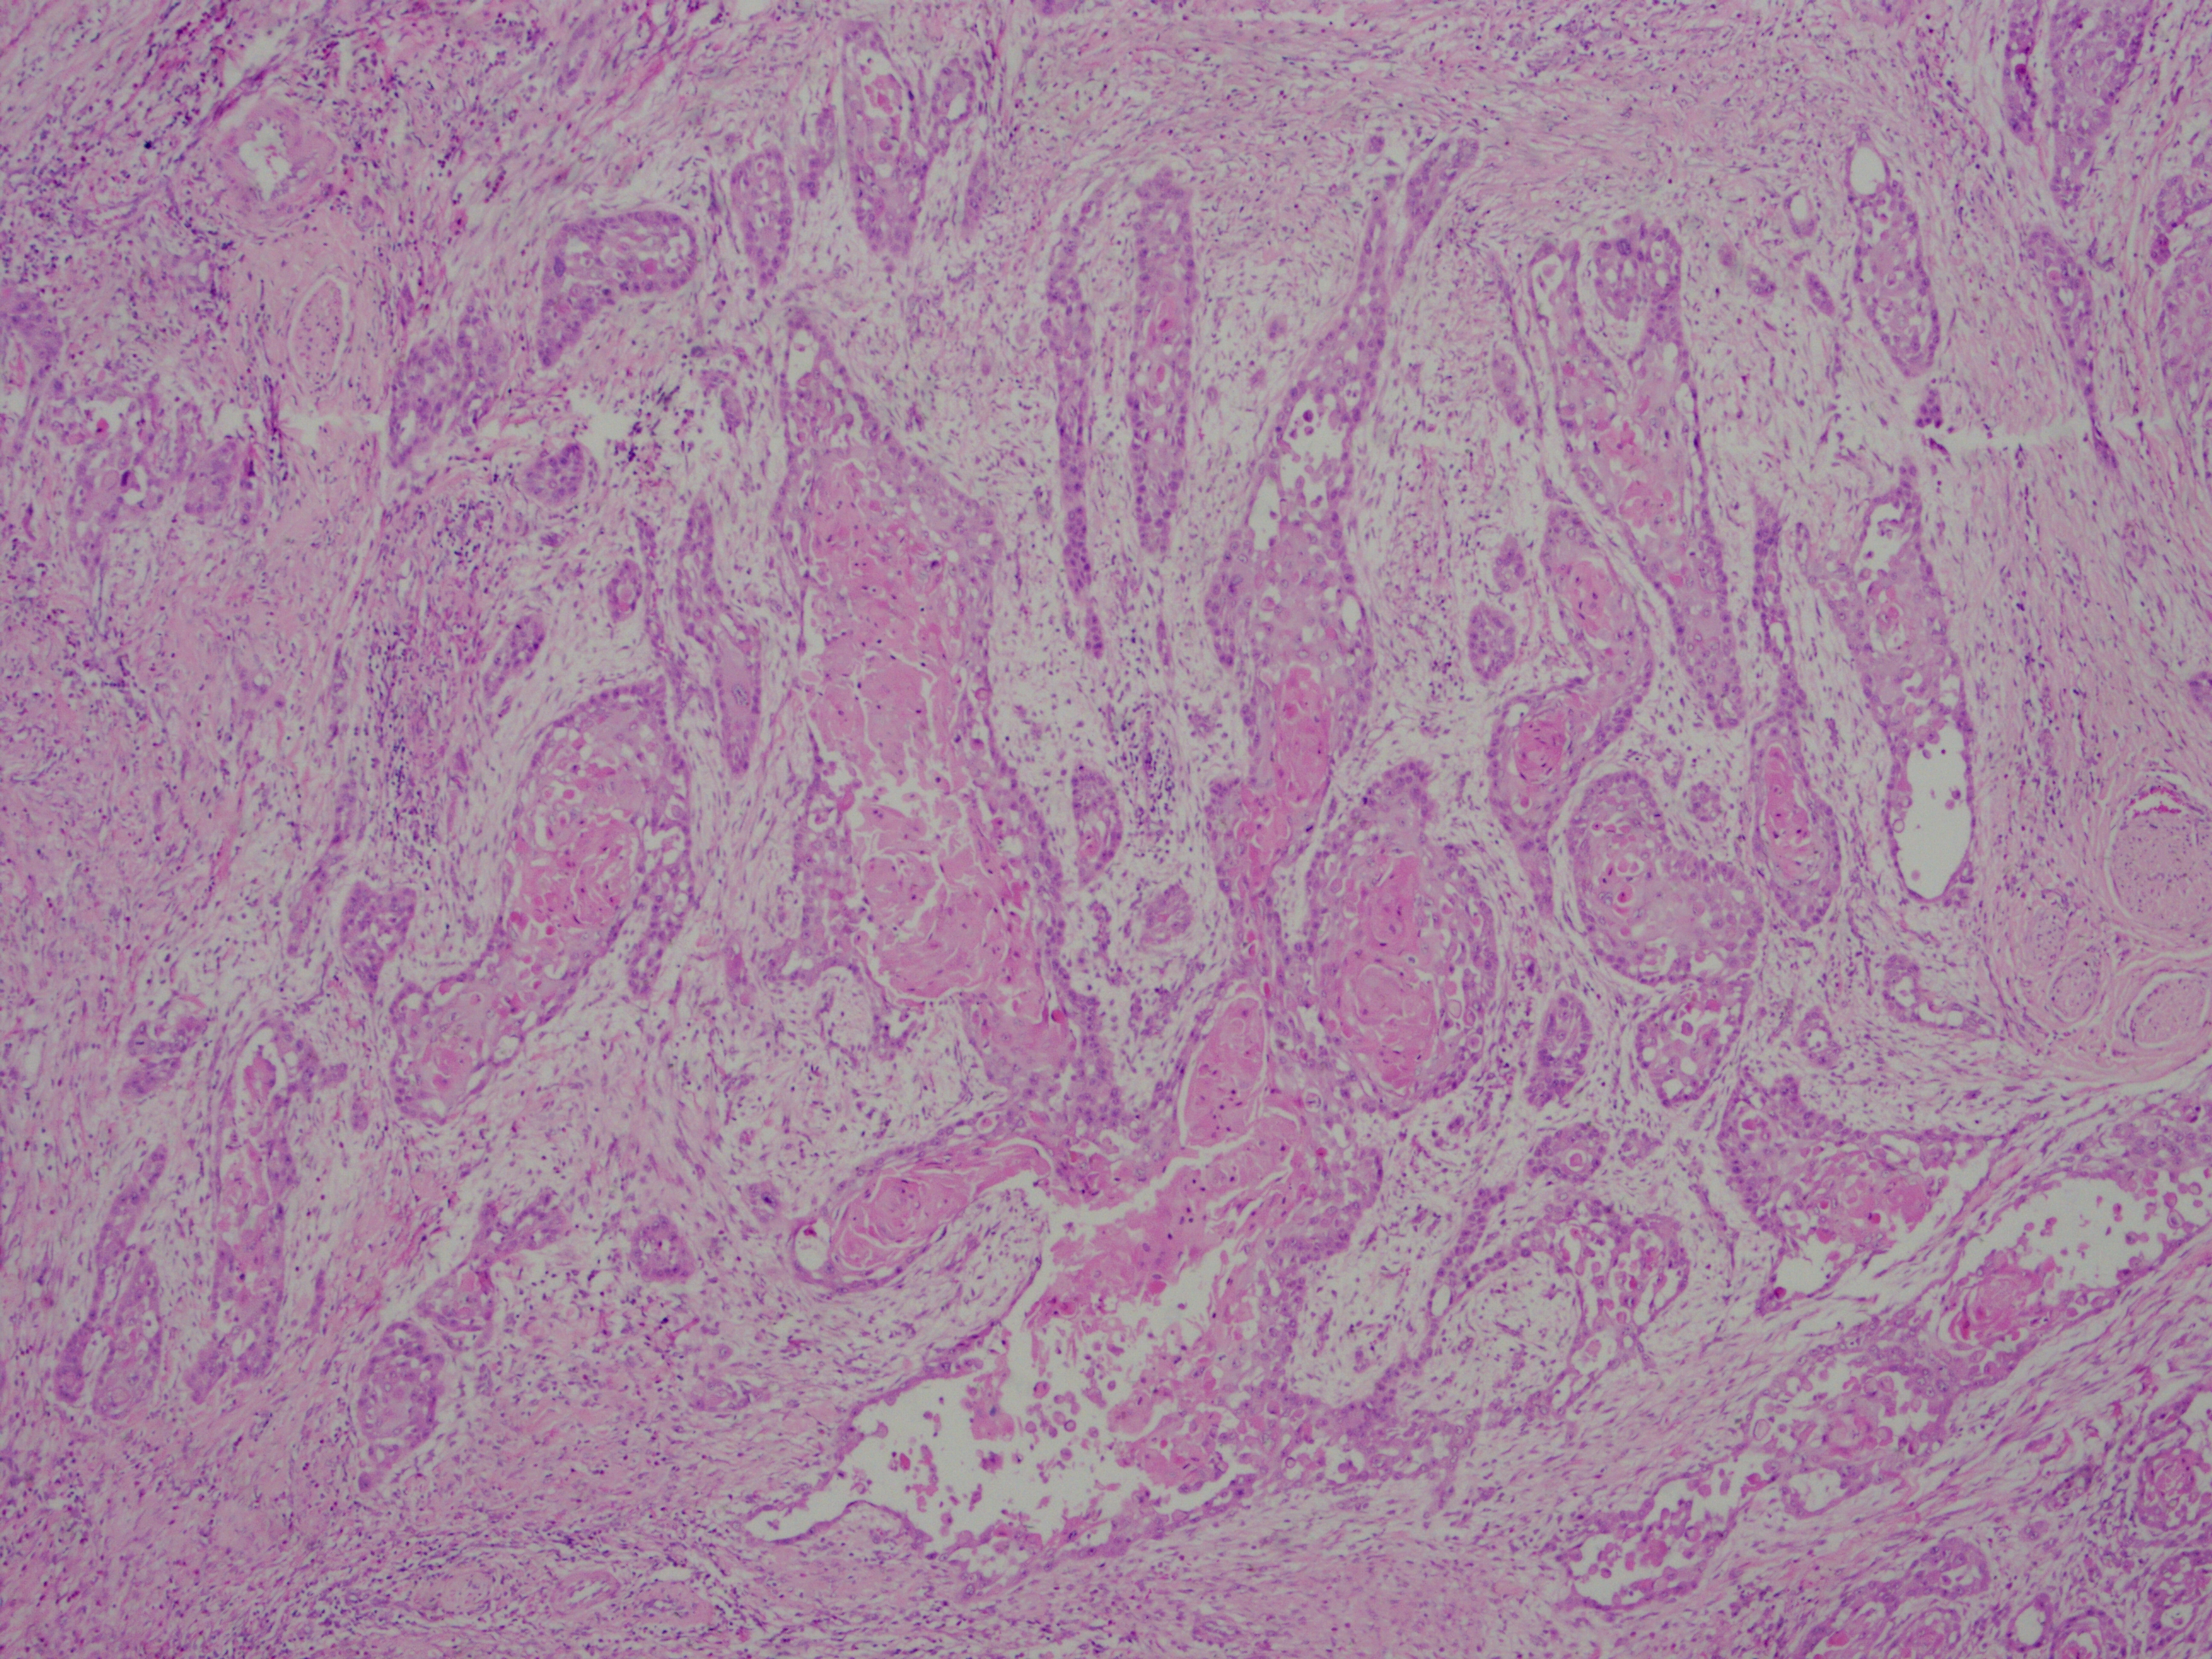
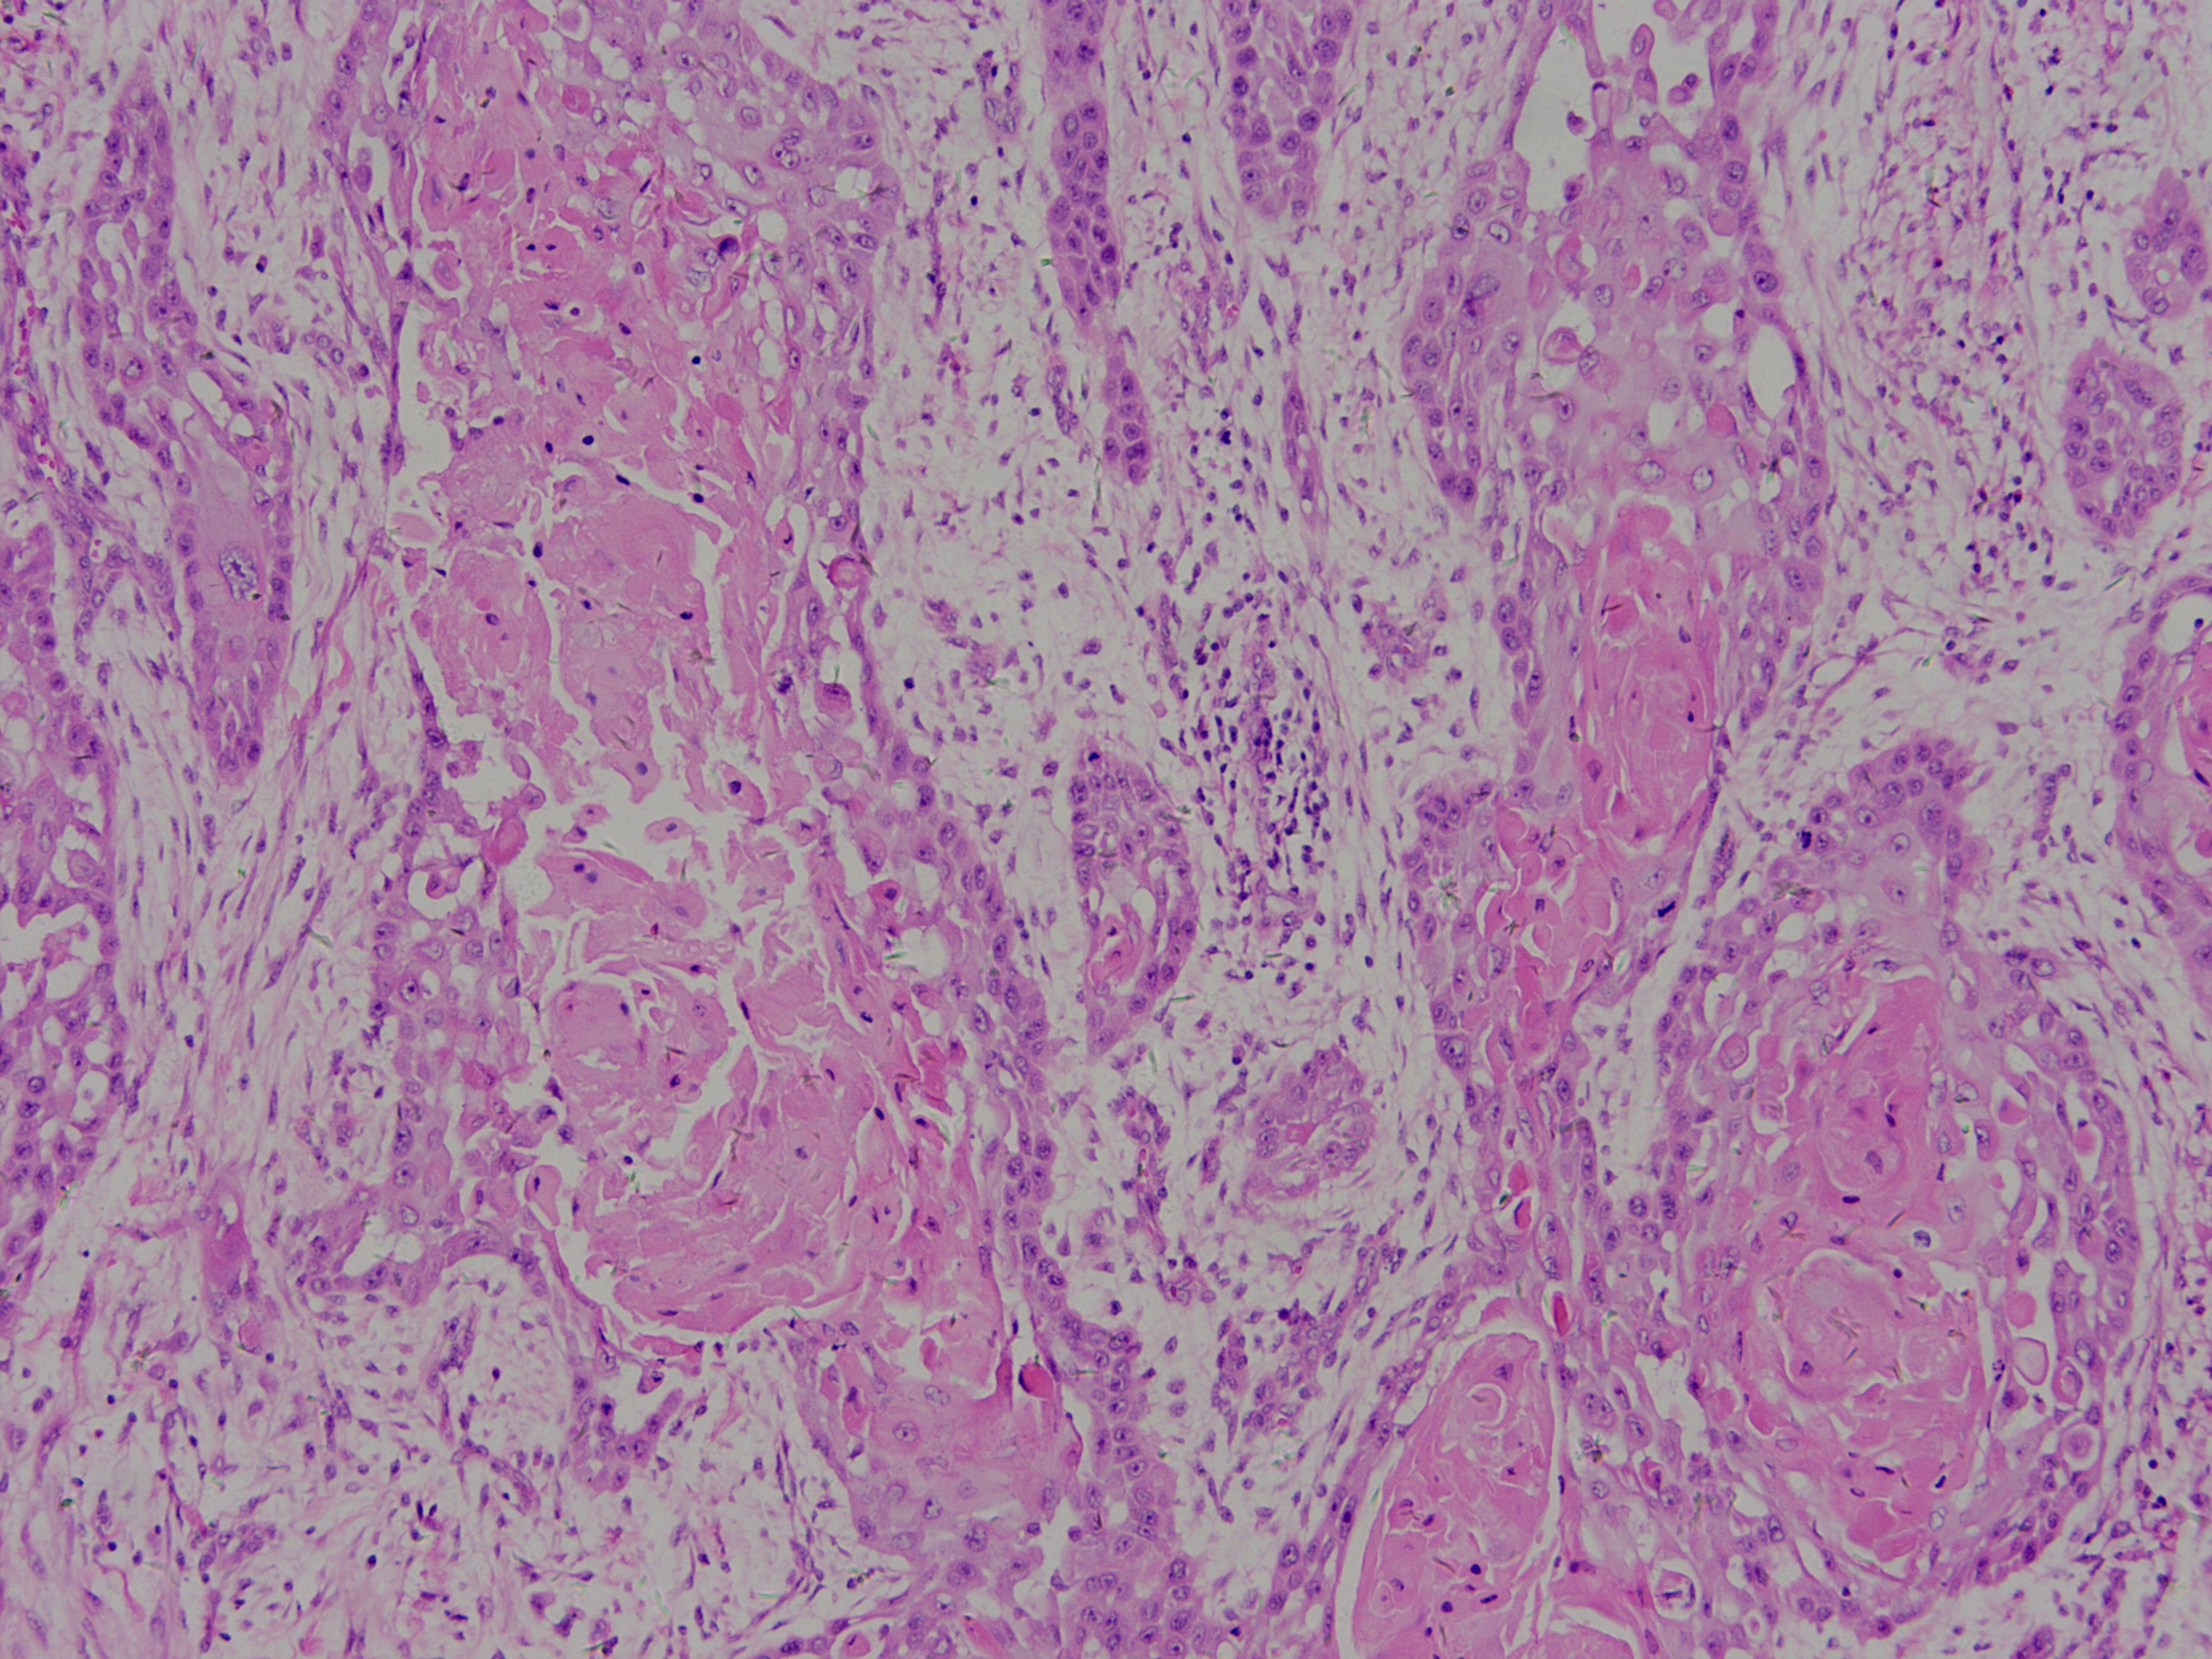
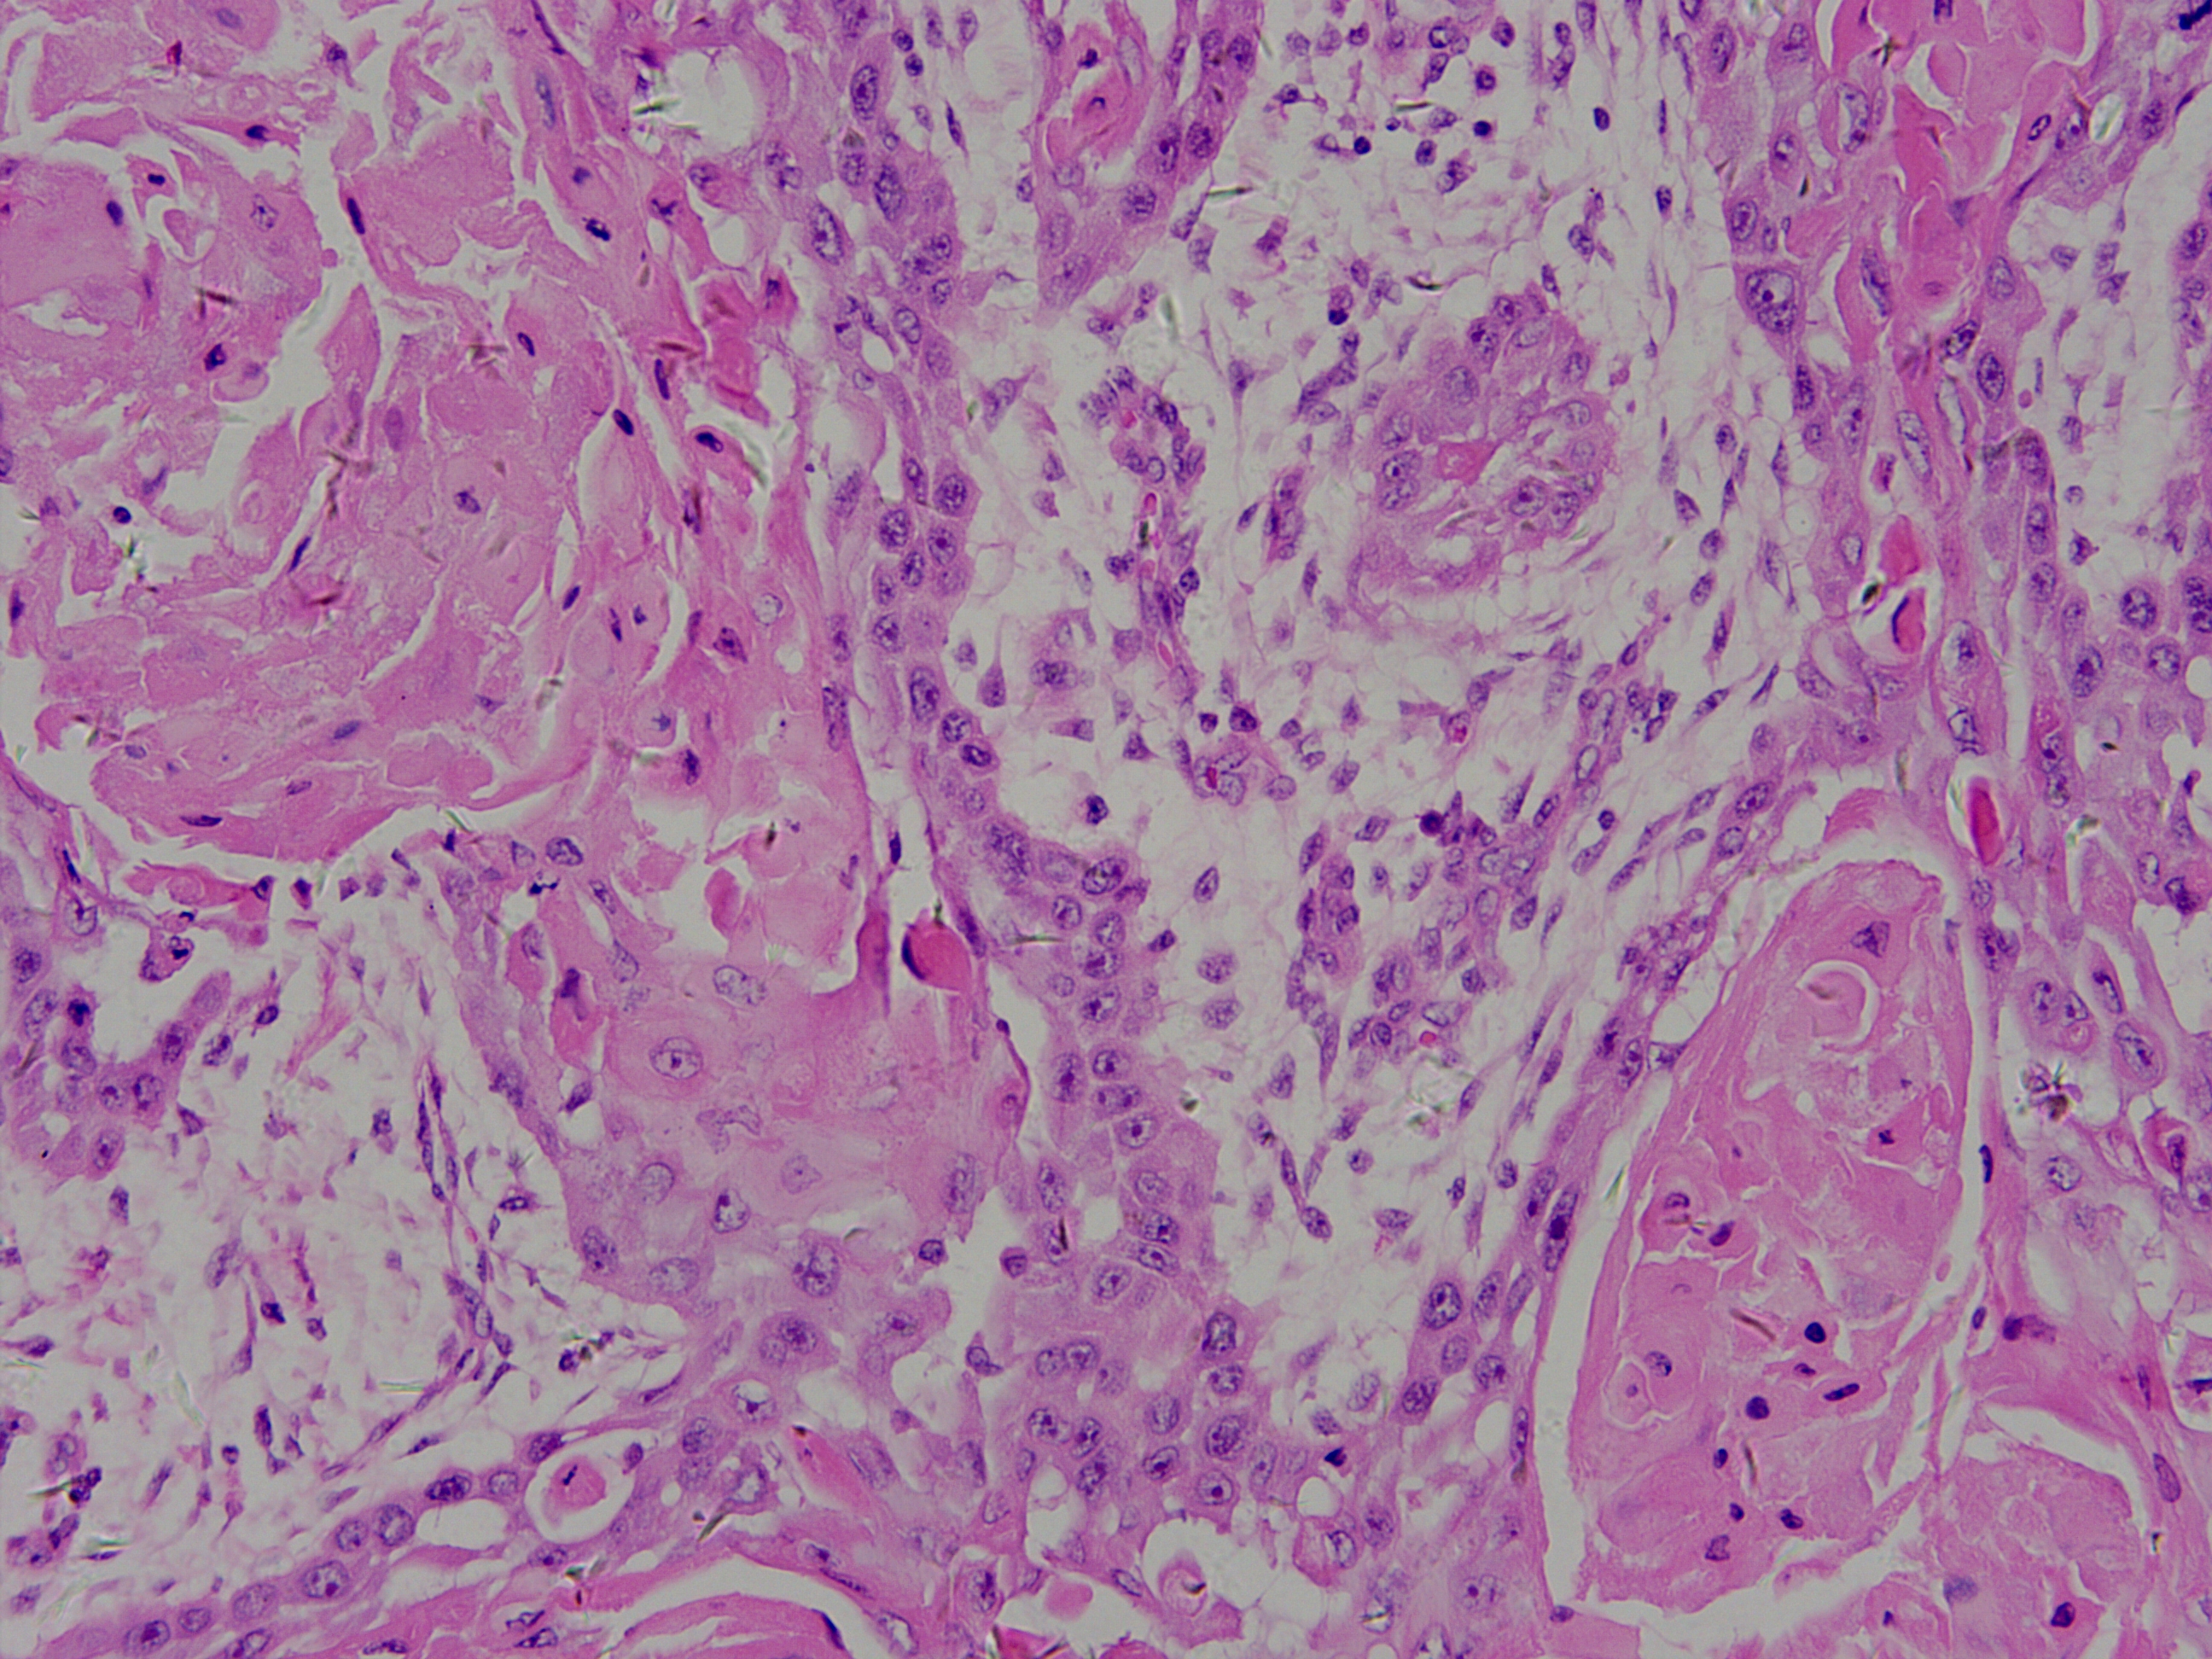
Light microscopy, hematoxylin and eosin stain, tissue from the gingiva or jaw. In view is the center of the lesion with objectives of 4×, 10× and 20×, in that order.
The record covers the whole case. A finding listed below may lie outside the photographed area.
Diagnosis: oral squamous cell carcinoma
Tumor differentiation: well differentiated
Vascular invasion: not noted
Perineural invasion (PNI): not noted
Lymph node metastasis: not noted
Surgical margin: clear of tumor